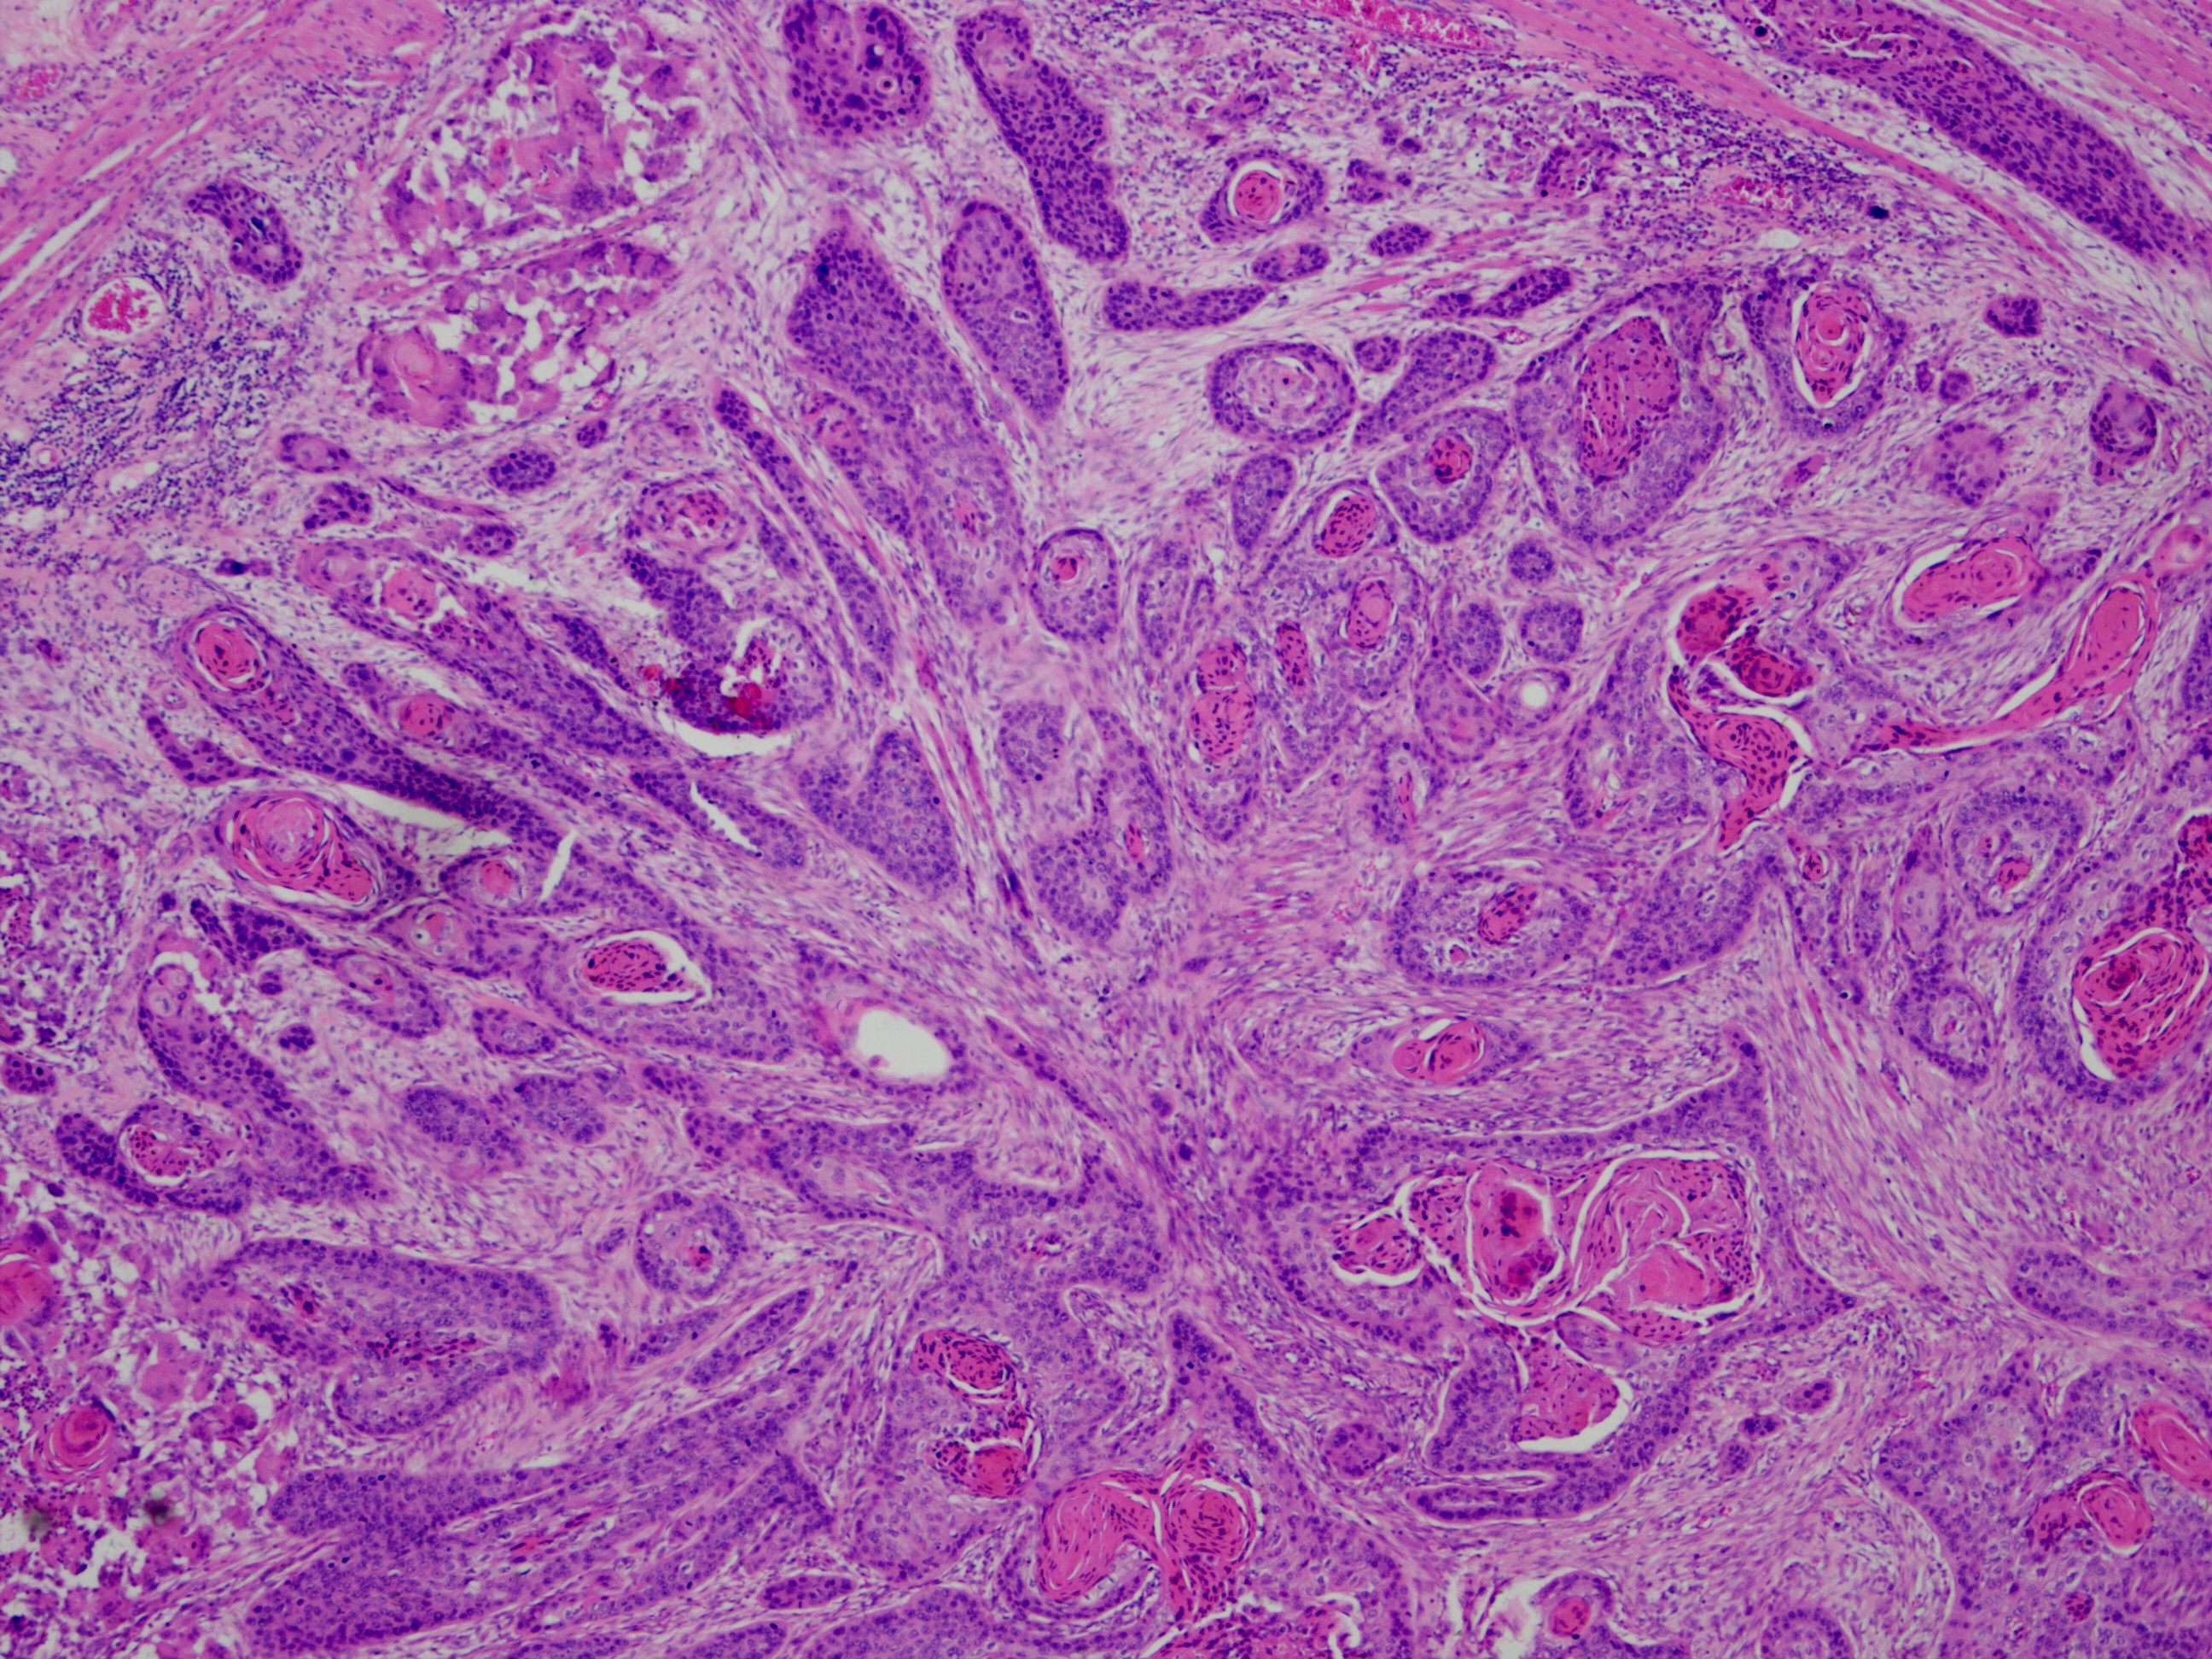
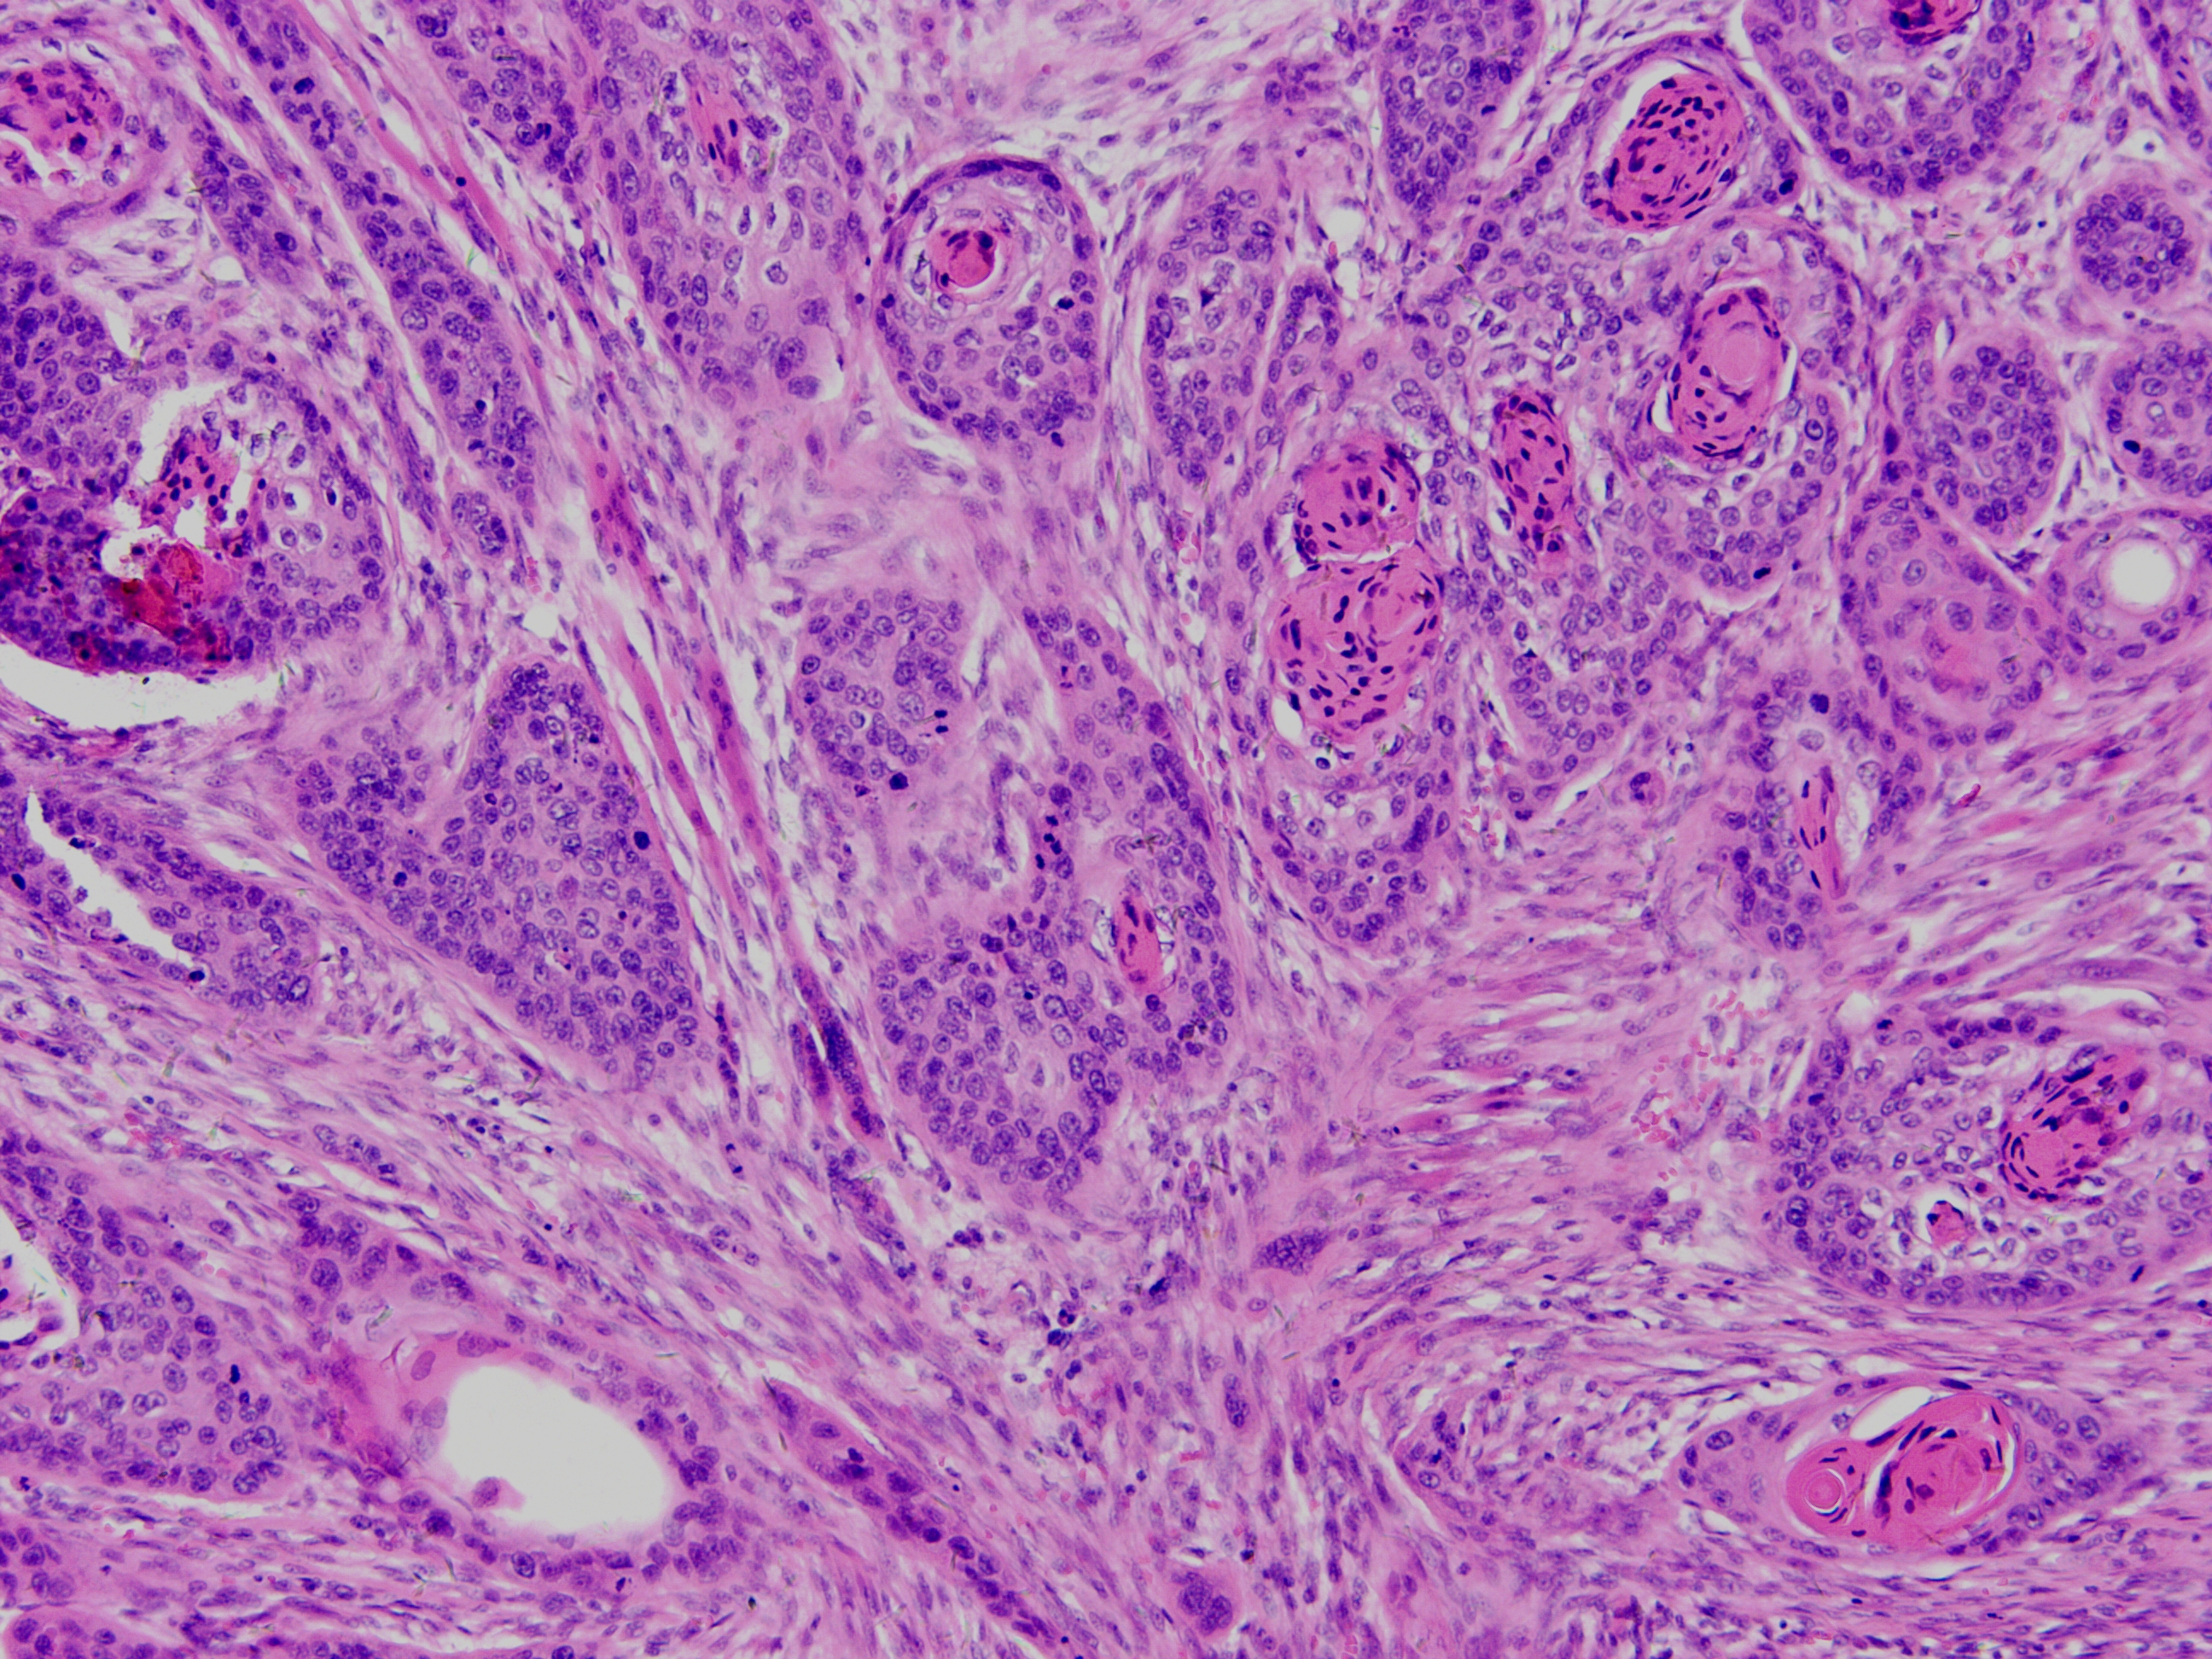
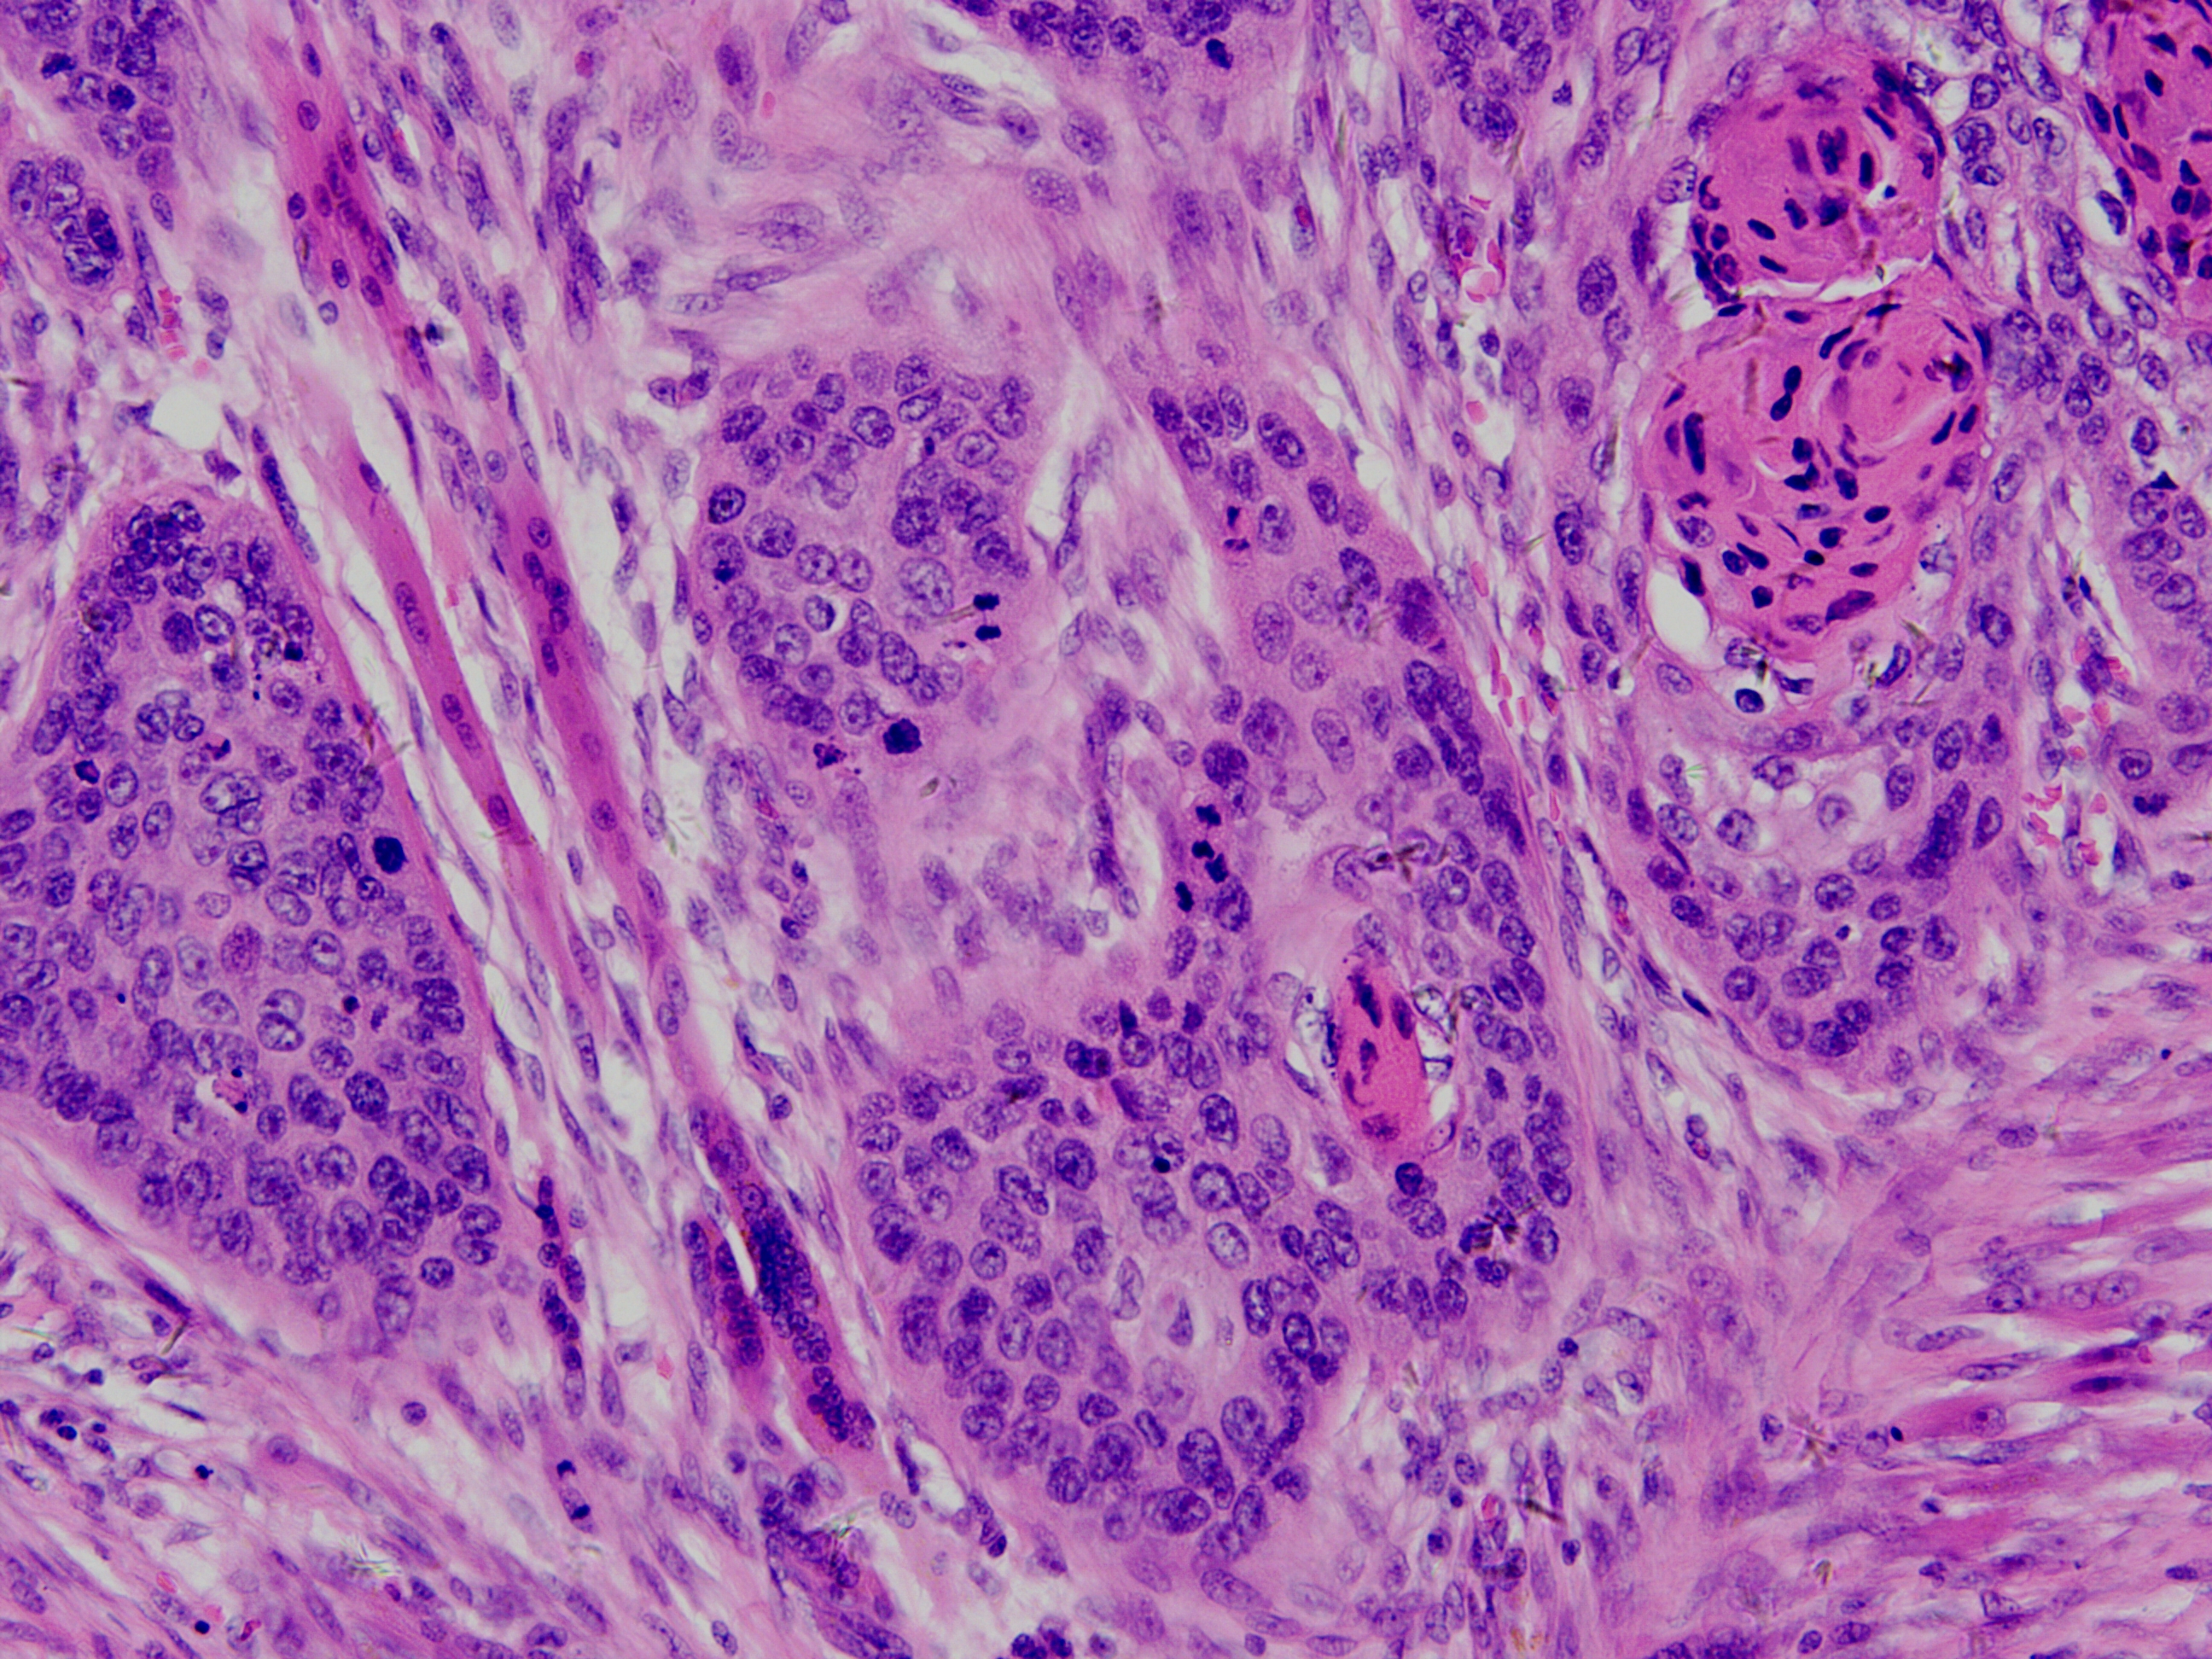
Paraffin section from the tongue, H&E: three microscope photos from the center of the lesion with objectives of 4×, 10× and 20×, in that order.
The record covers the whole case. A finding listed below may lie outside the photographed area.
The diagnosis is moderately differentiated oral squamous cell carcinoma. The record does not list perineural invasion, intravascular tumor emboli or regional lymph node metastasis. The record gives the resection margin as clear of tumor.